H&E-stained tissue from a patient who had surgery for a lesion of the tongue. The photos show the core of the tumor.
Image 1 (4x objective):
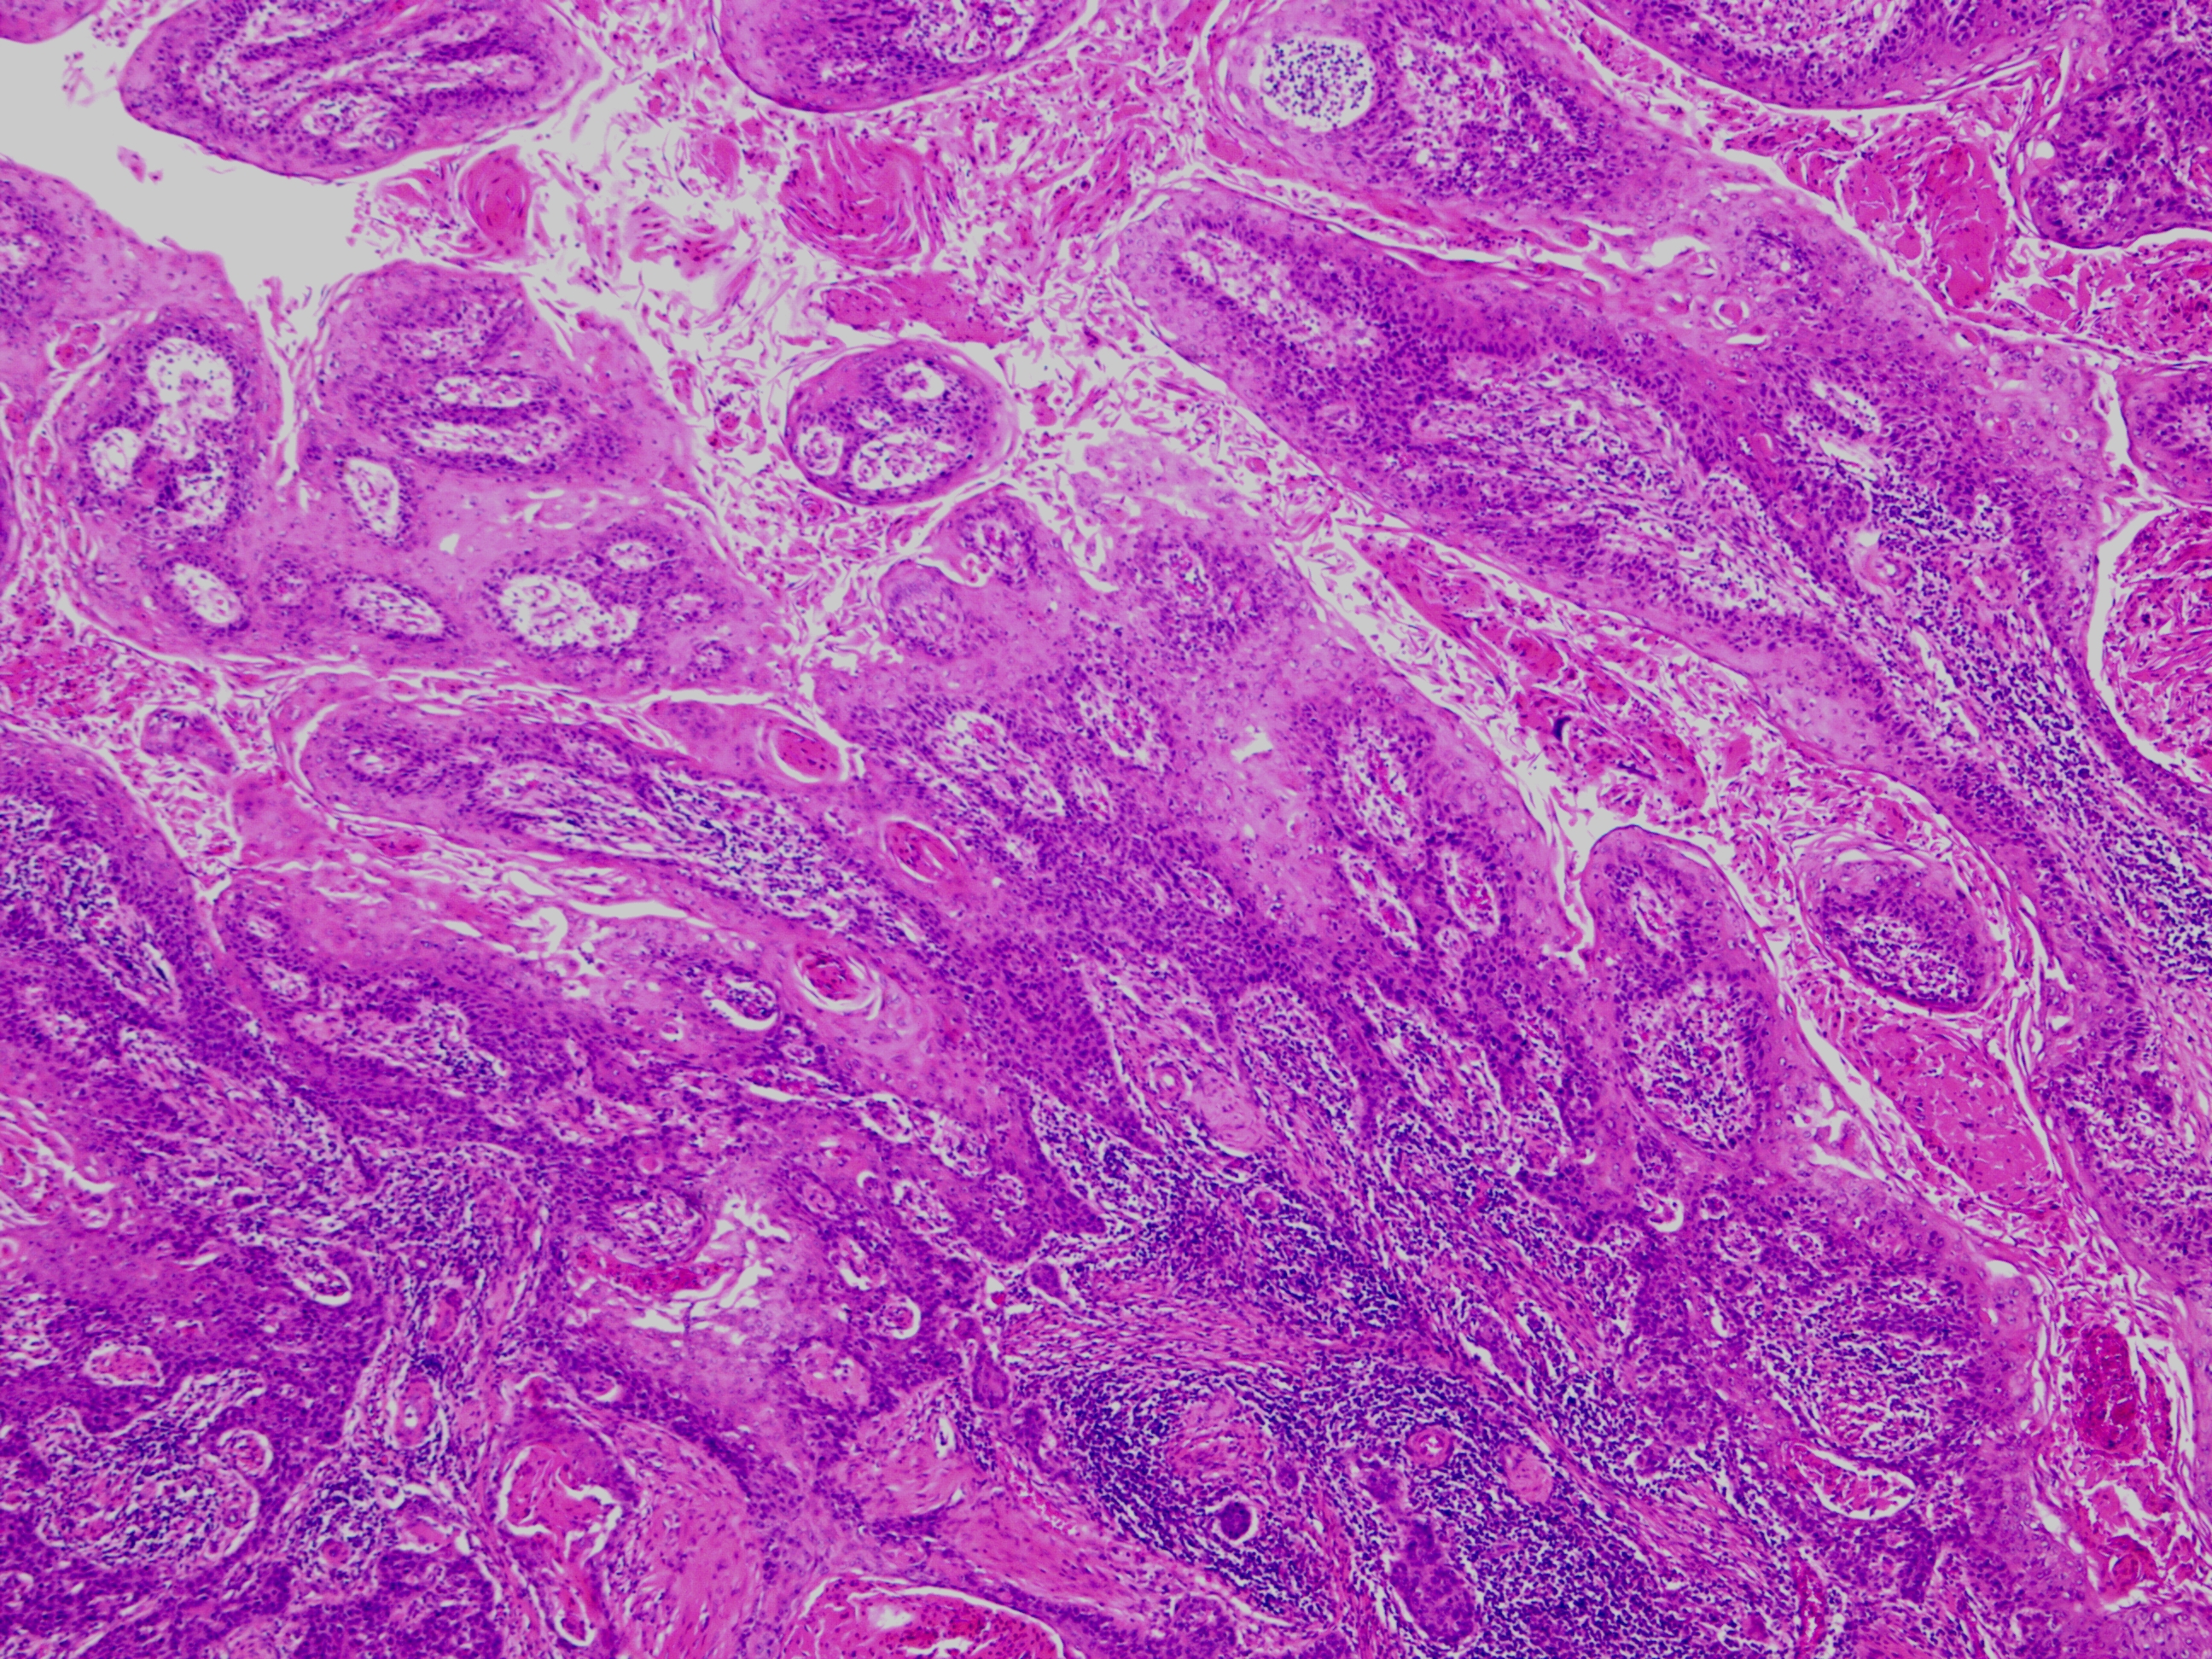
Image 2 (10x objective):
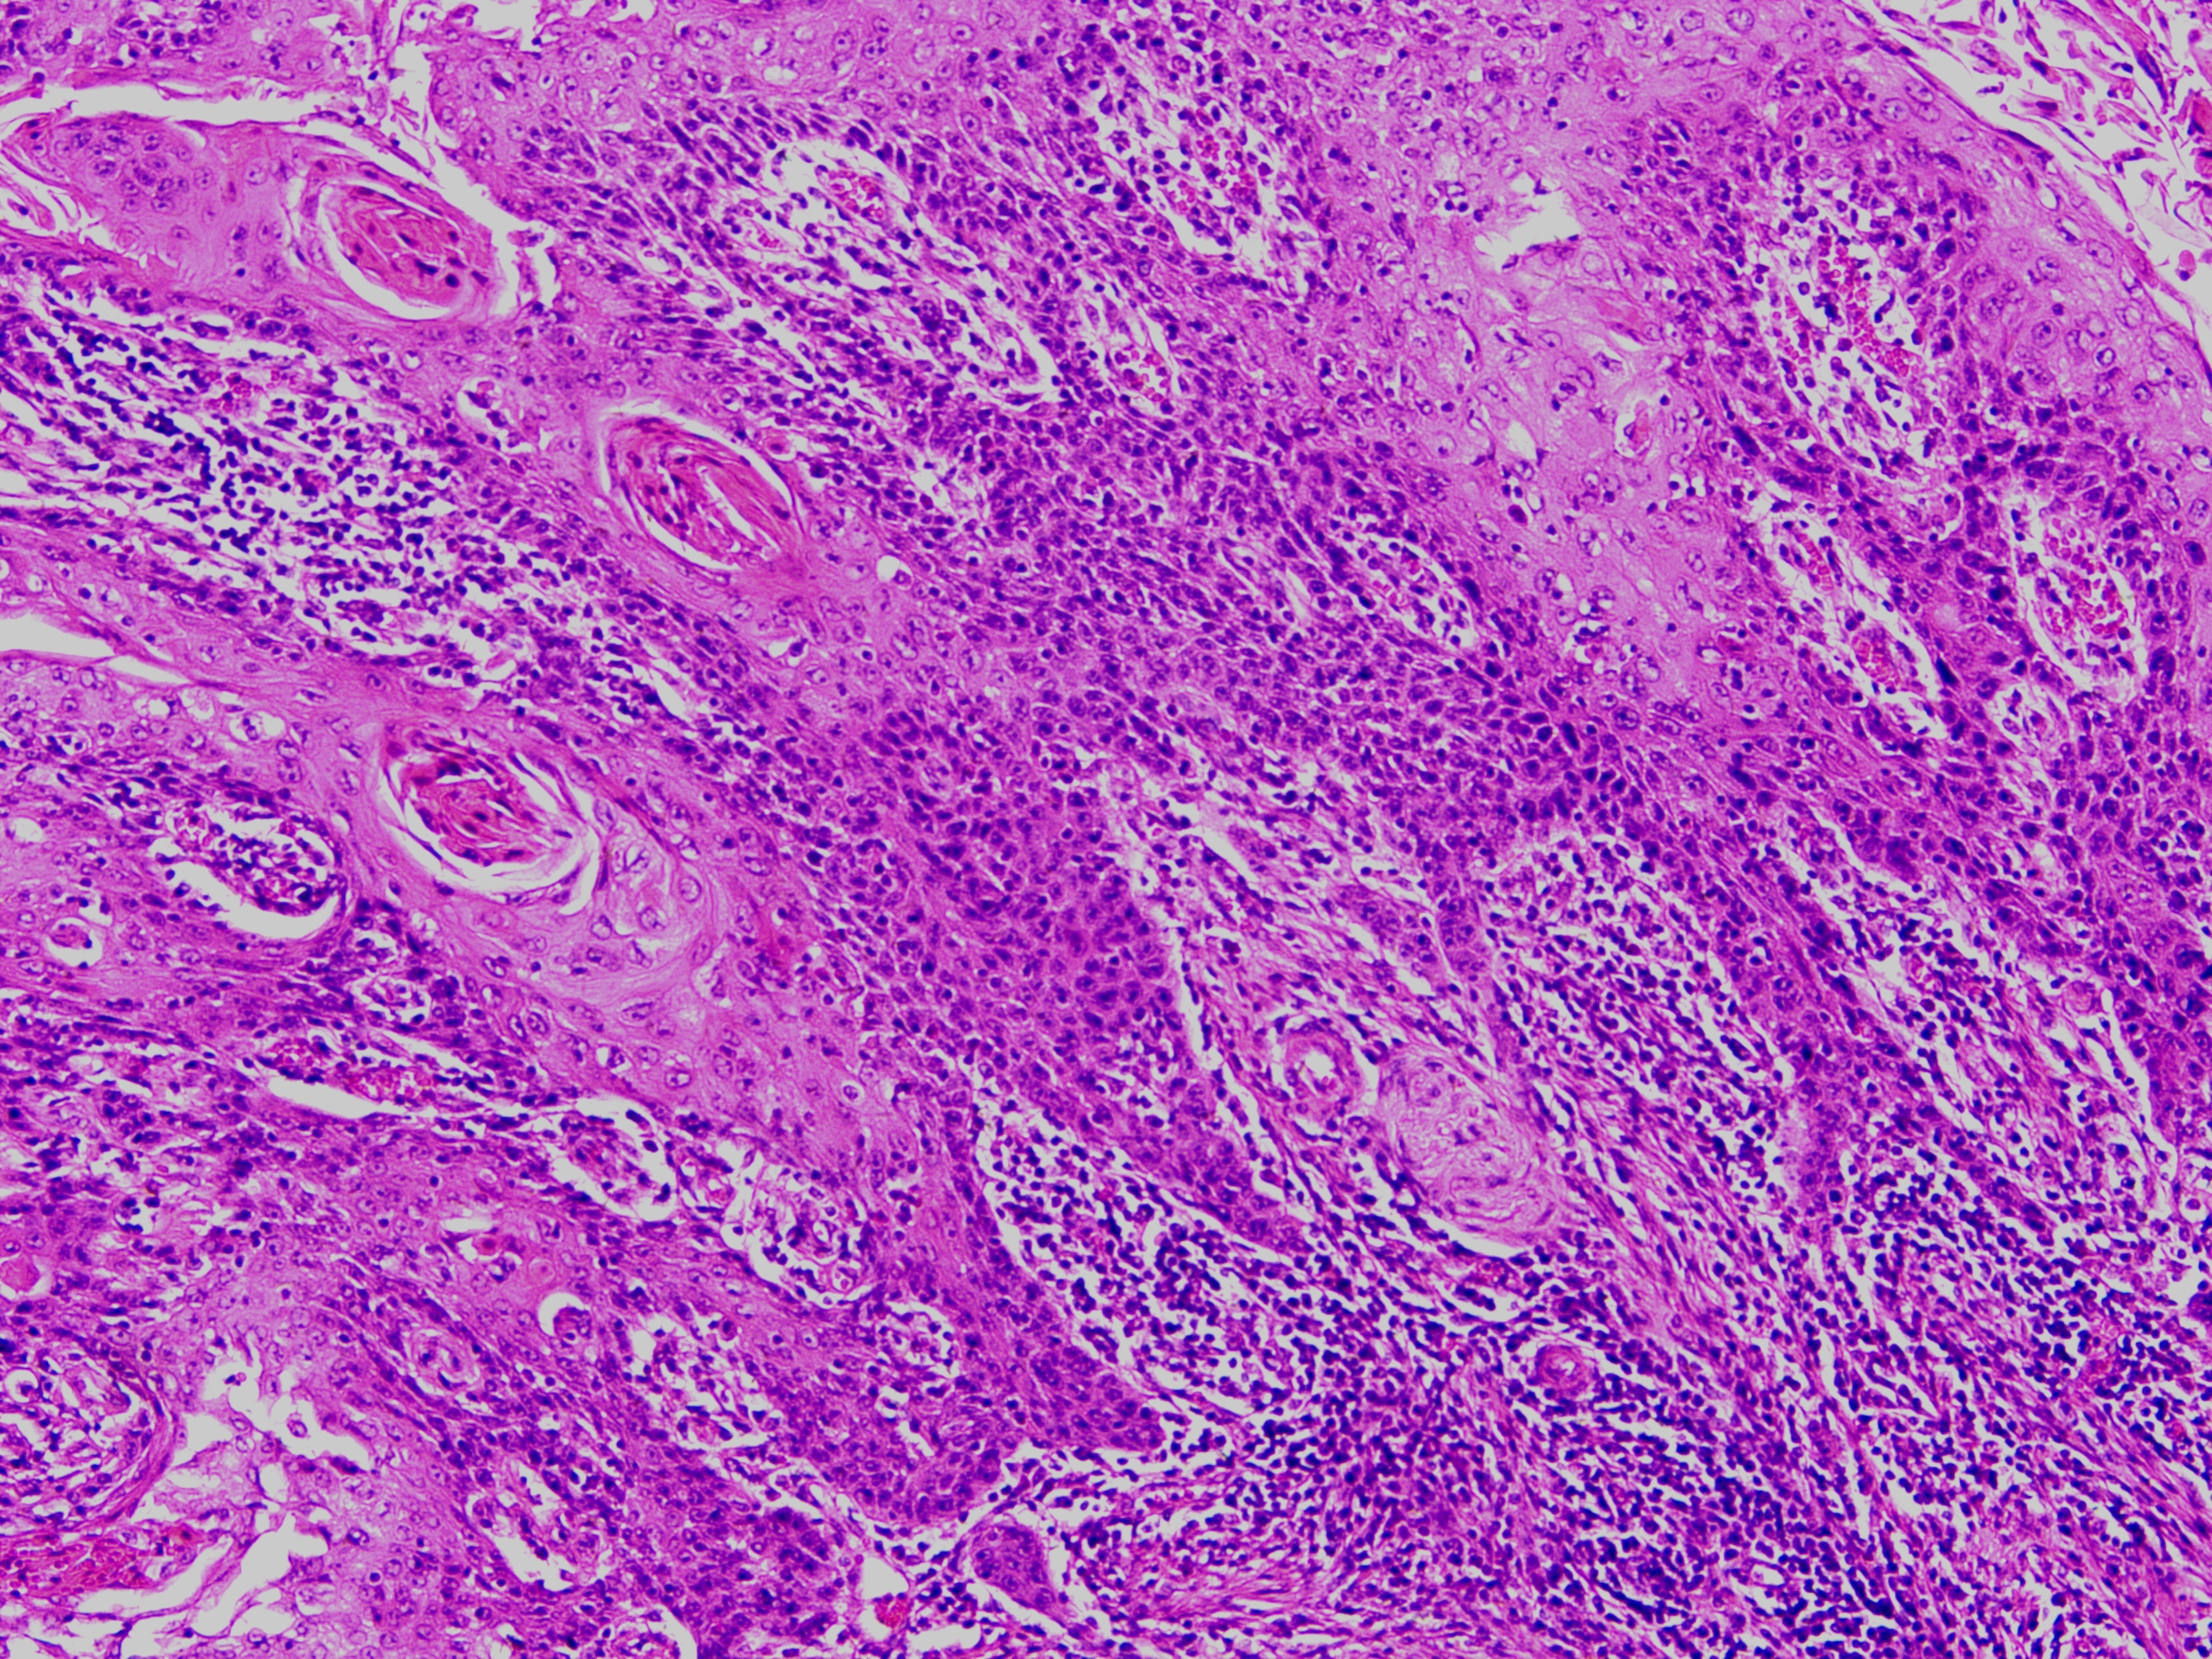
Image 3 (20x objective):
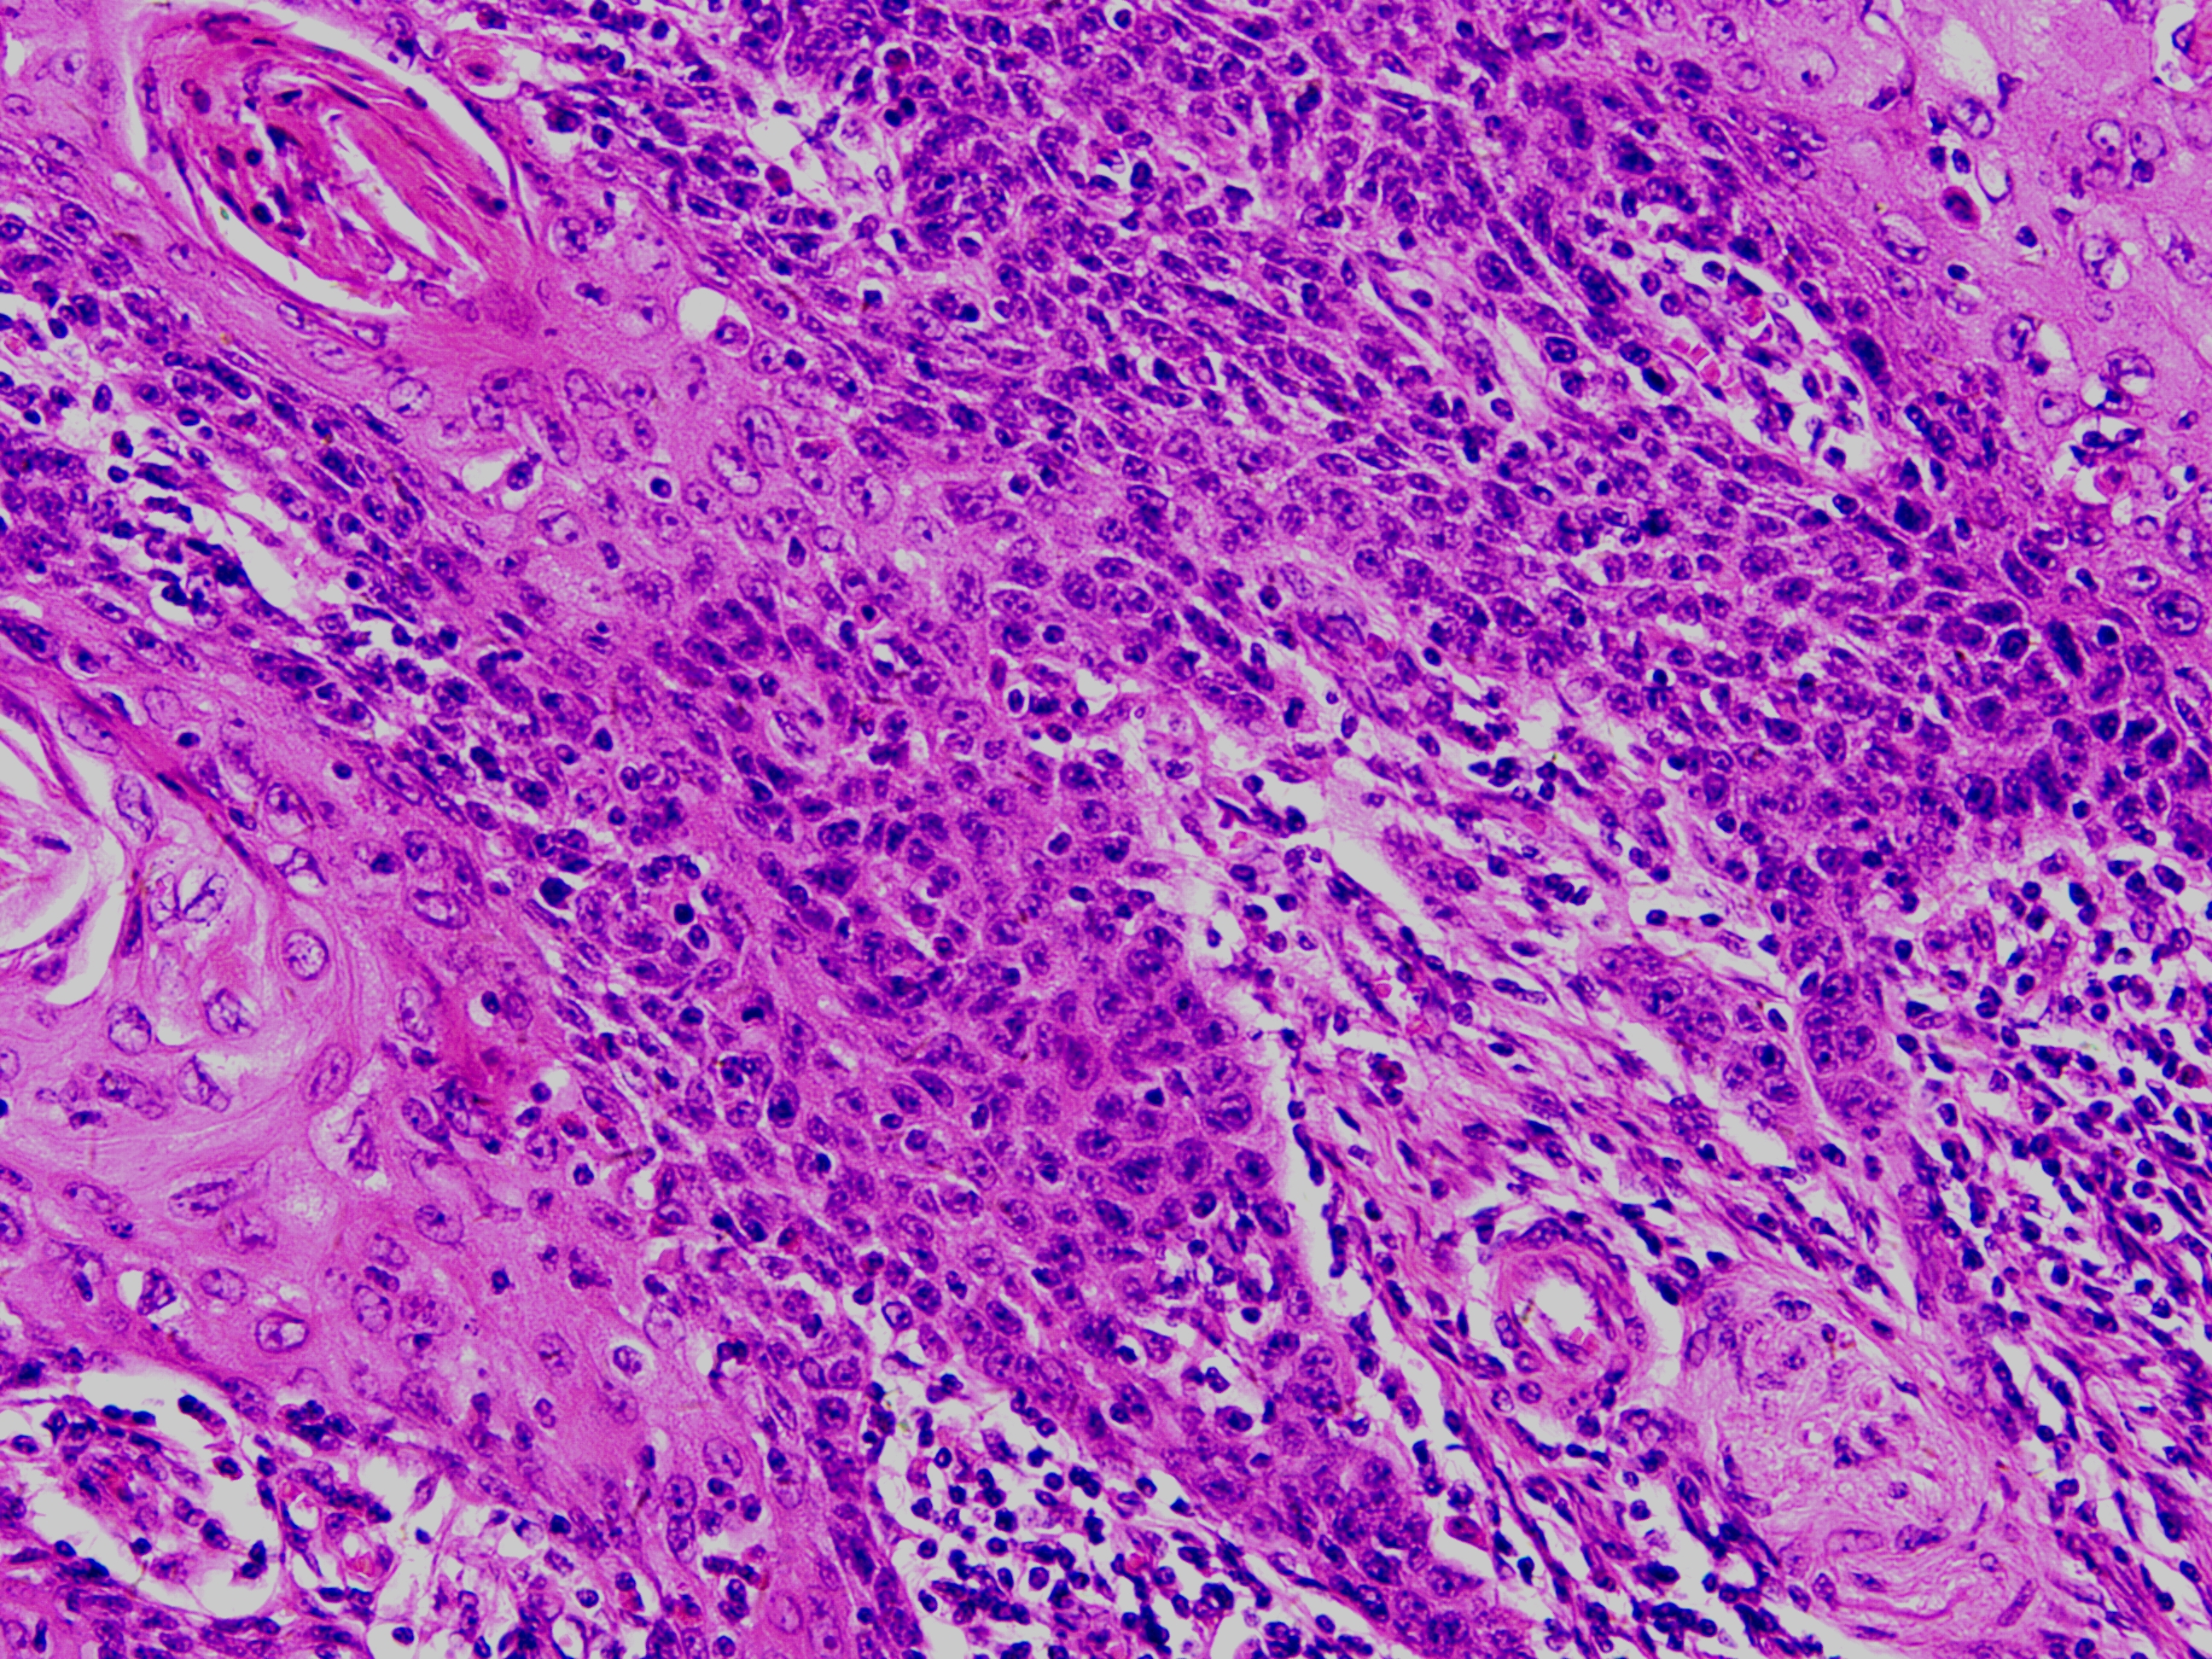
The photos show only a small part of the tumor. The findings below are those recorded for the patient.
{
  "diagnosis": "squamous cell carcinoma",
  "differentiation": "moderately differentiated",
  "recorded_in_chart": {
    "perineural_invasion": false,
    "vascular_invasion": false,
    "lymph_node_metastasis": true,
    "surgical_margin": "negative"
  }
}